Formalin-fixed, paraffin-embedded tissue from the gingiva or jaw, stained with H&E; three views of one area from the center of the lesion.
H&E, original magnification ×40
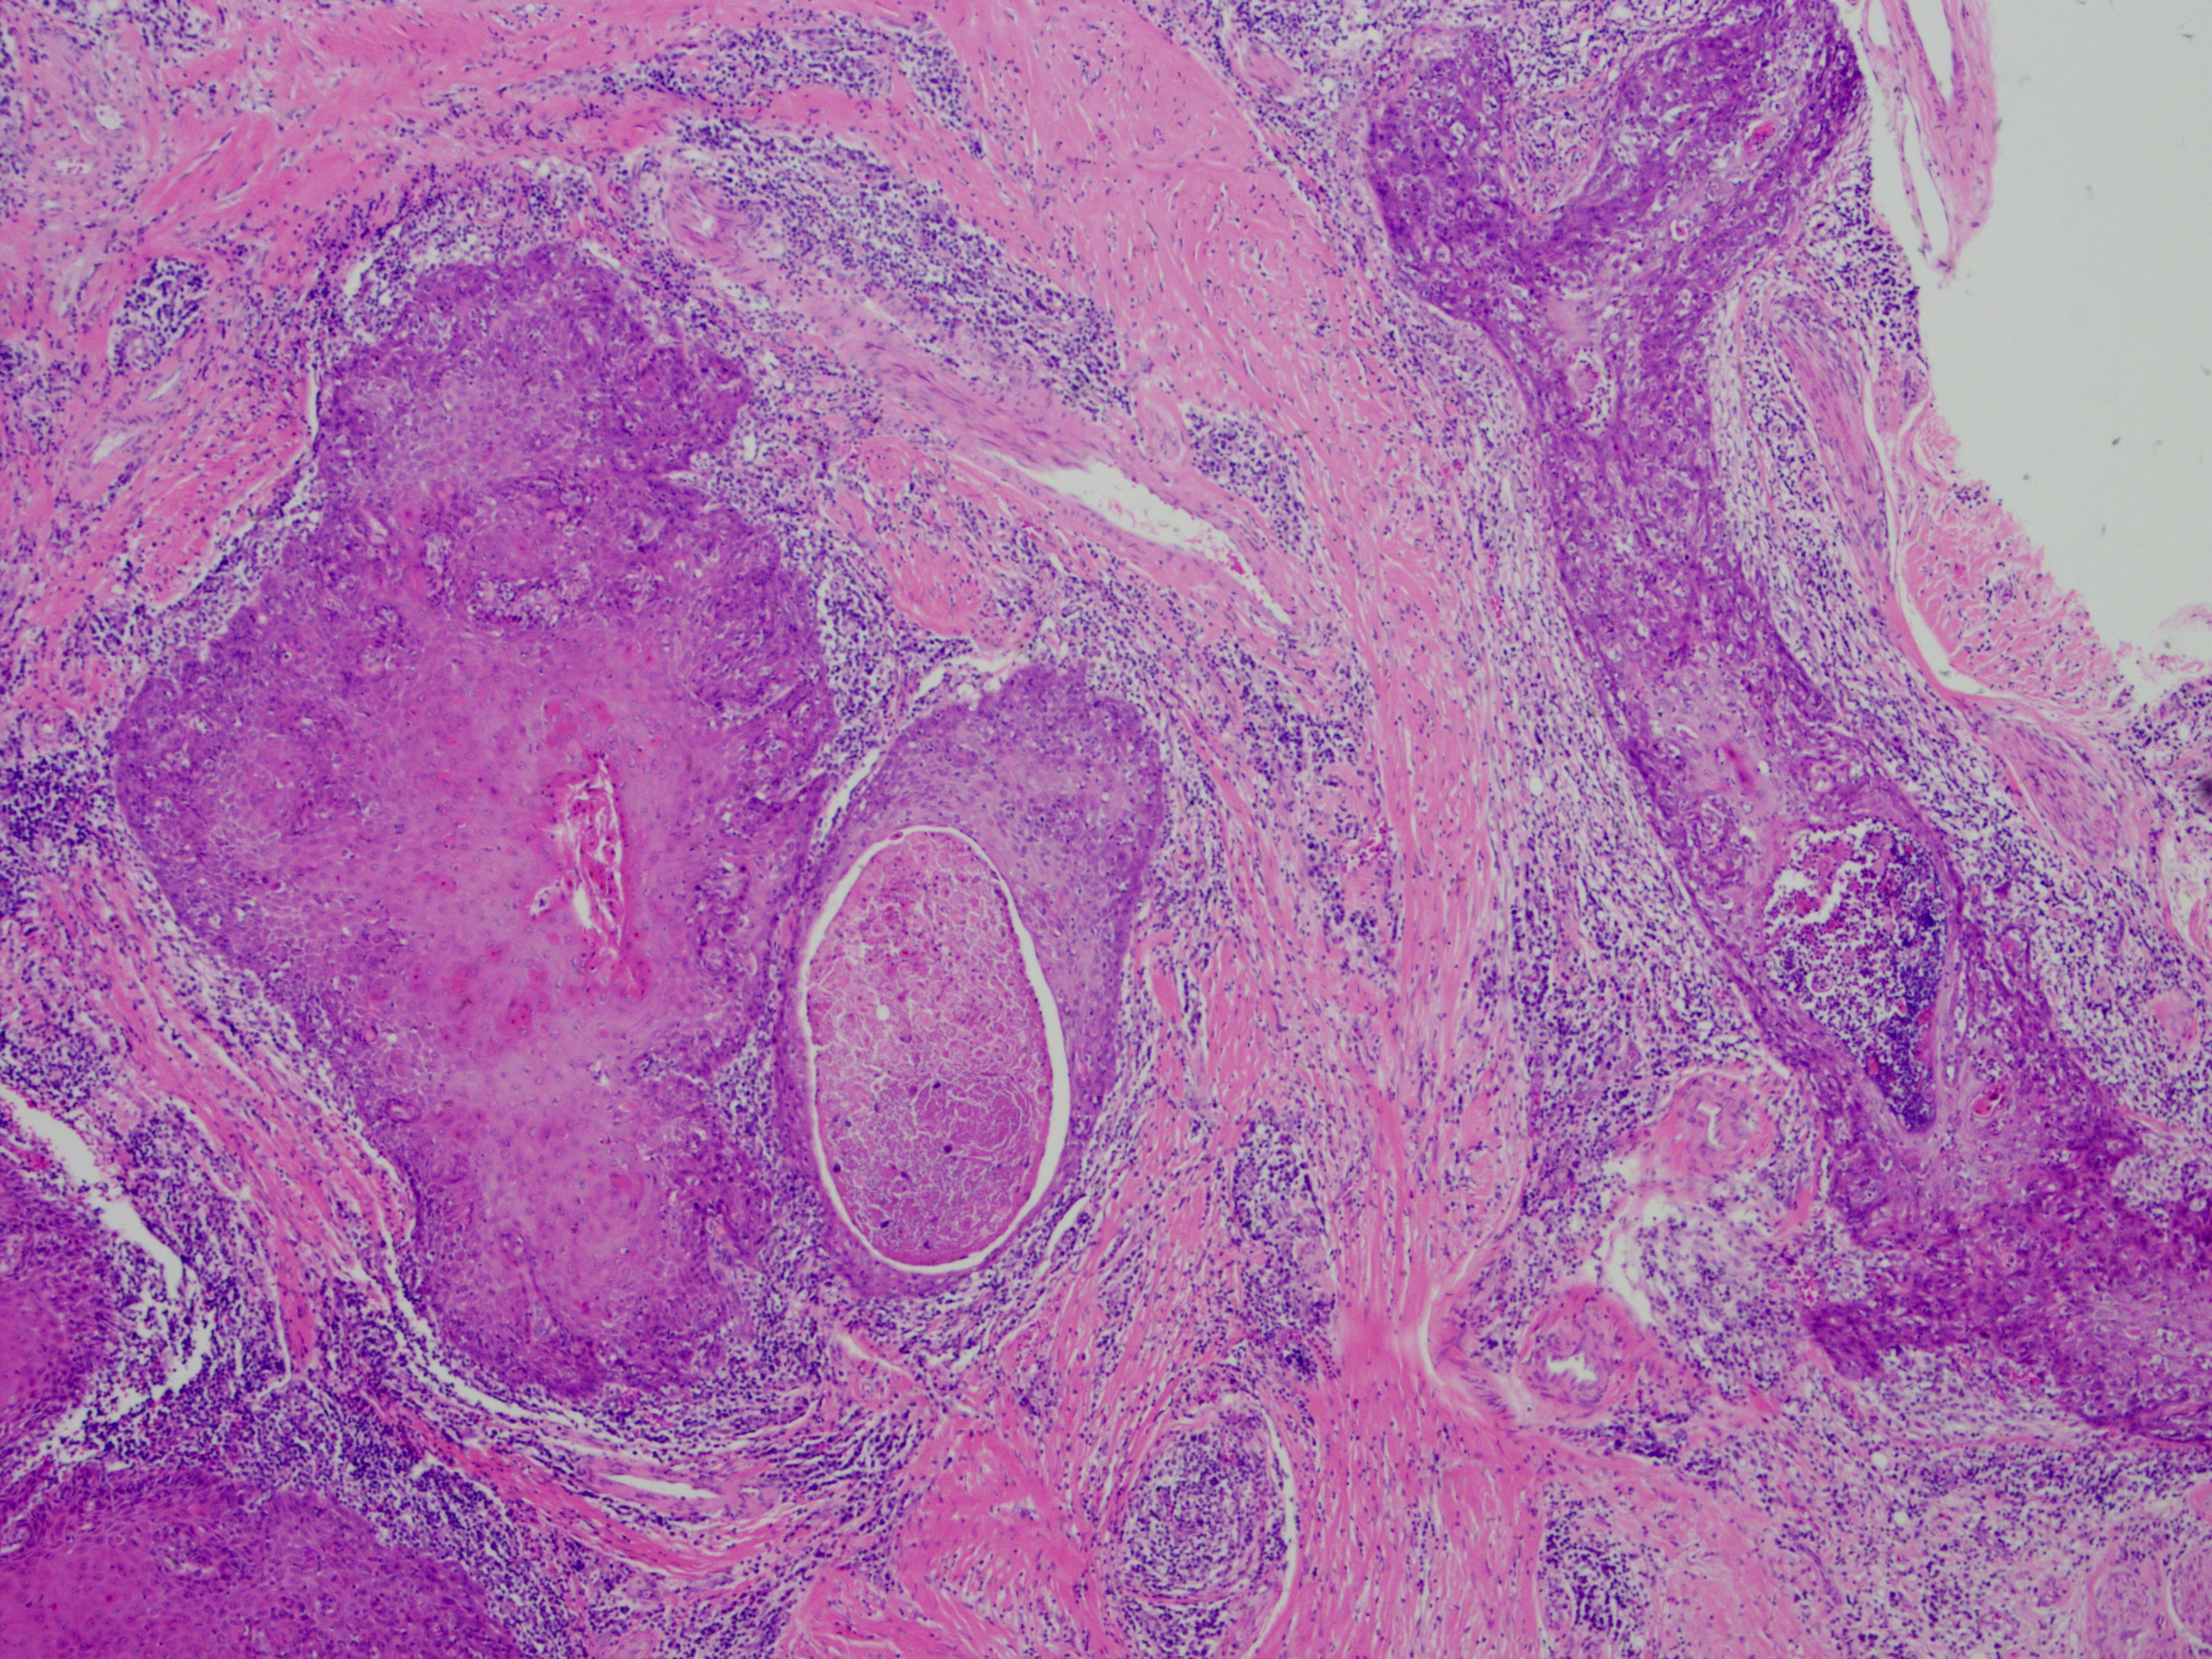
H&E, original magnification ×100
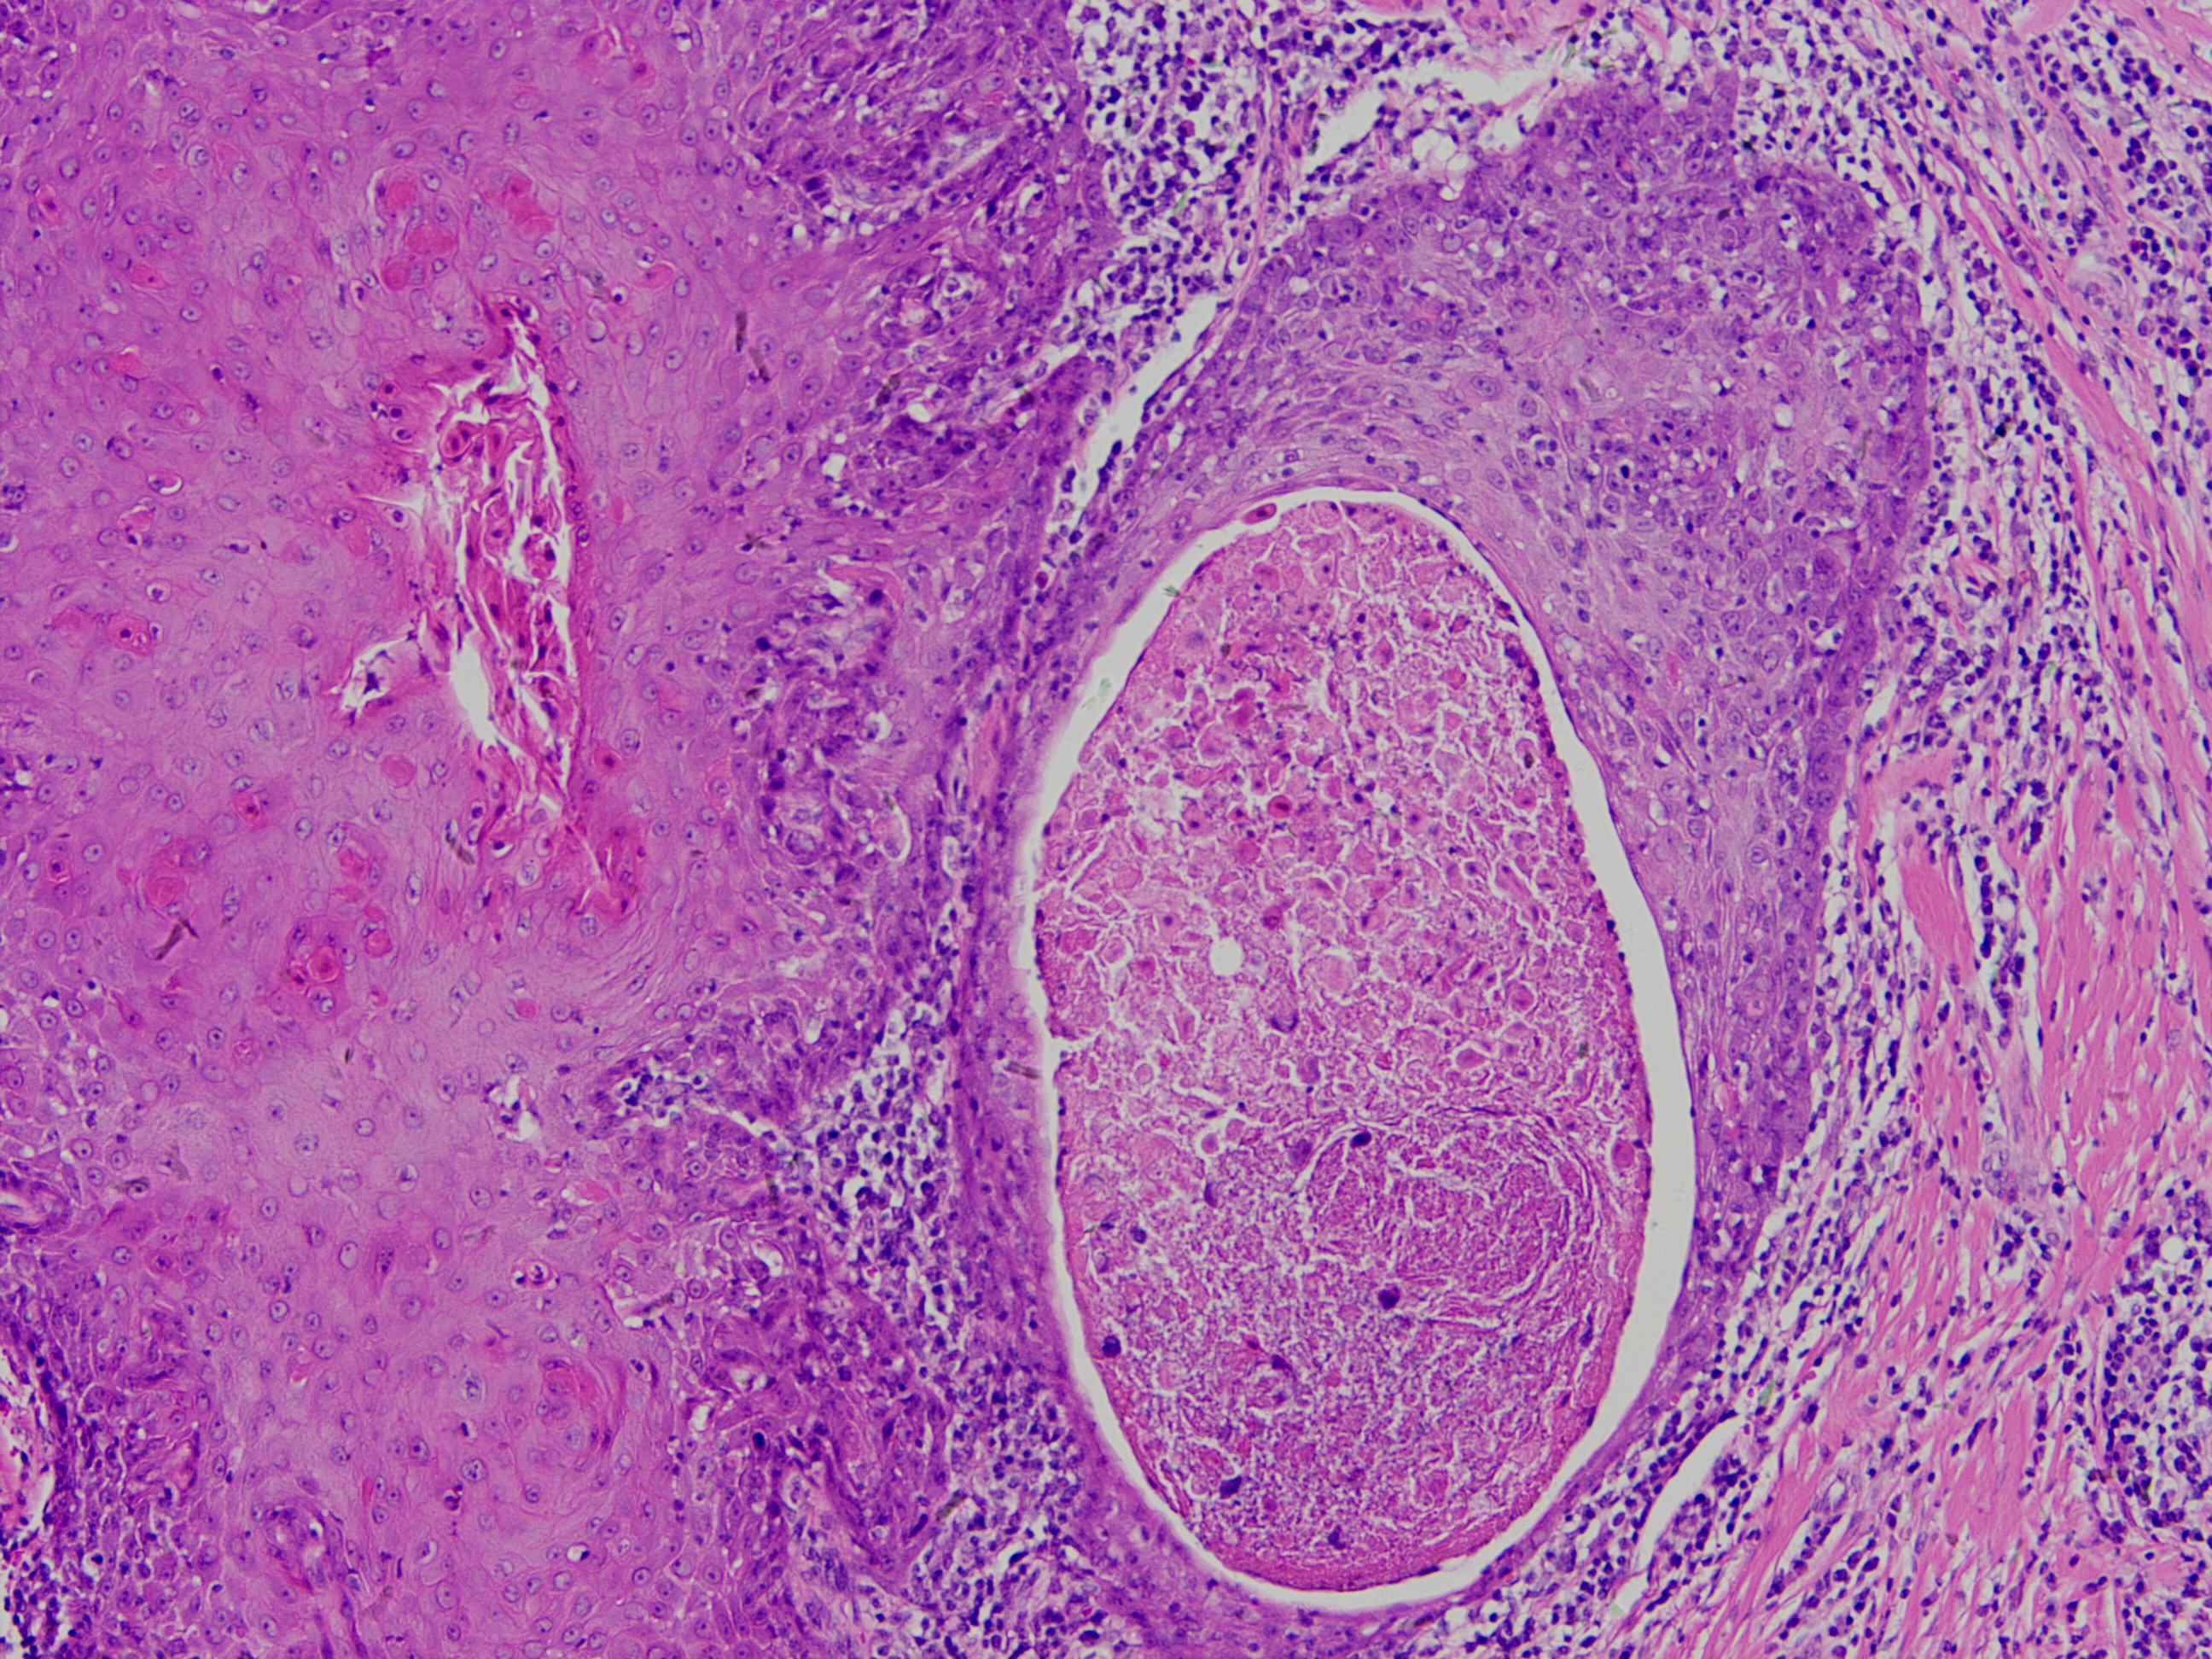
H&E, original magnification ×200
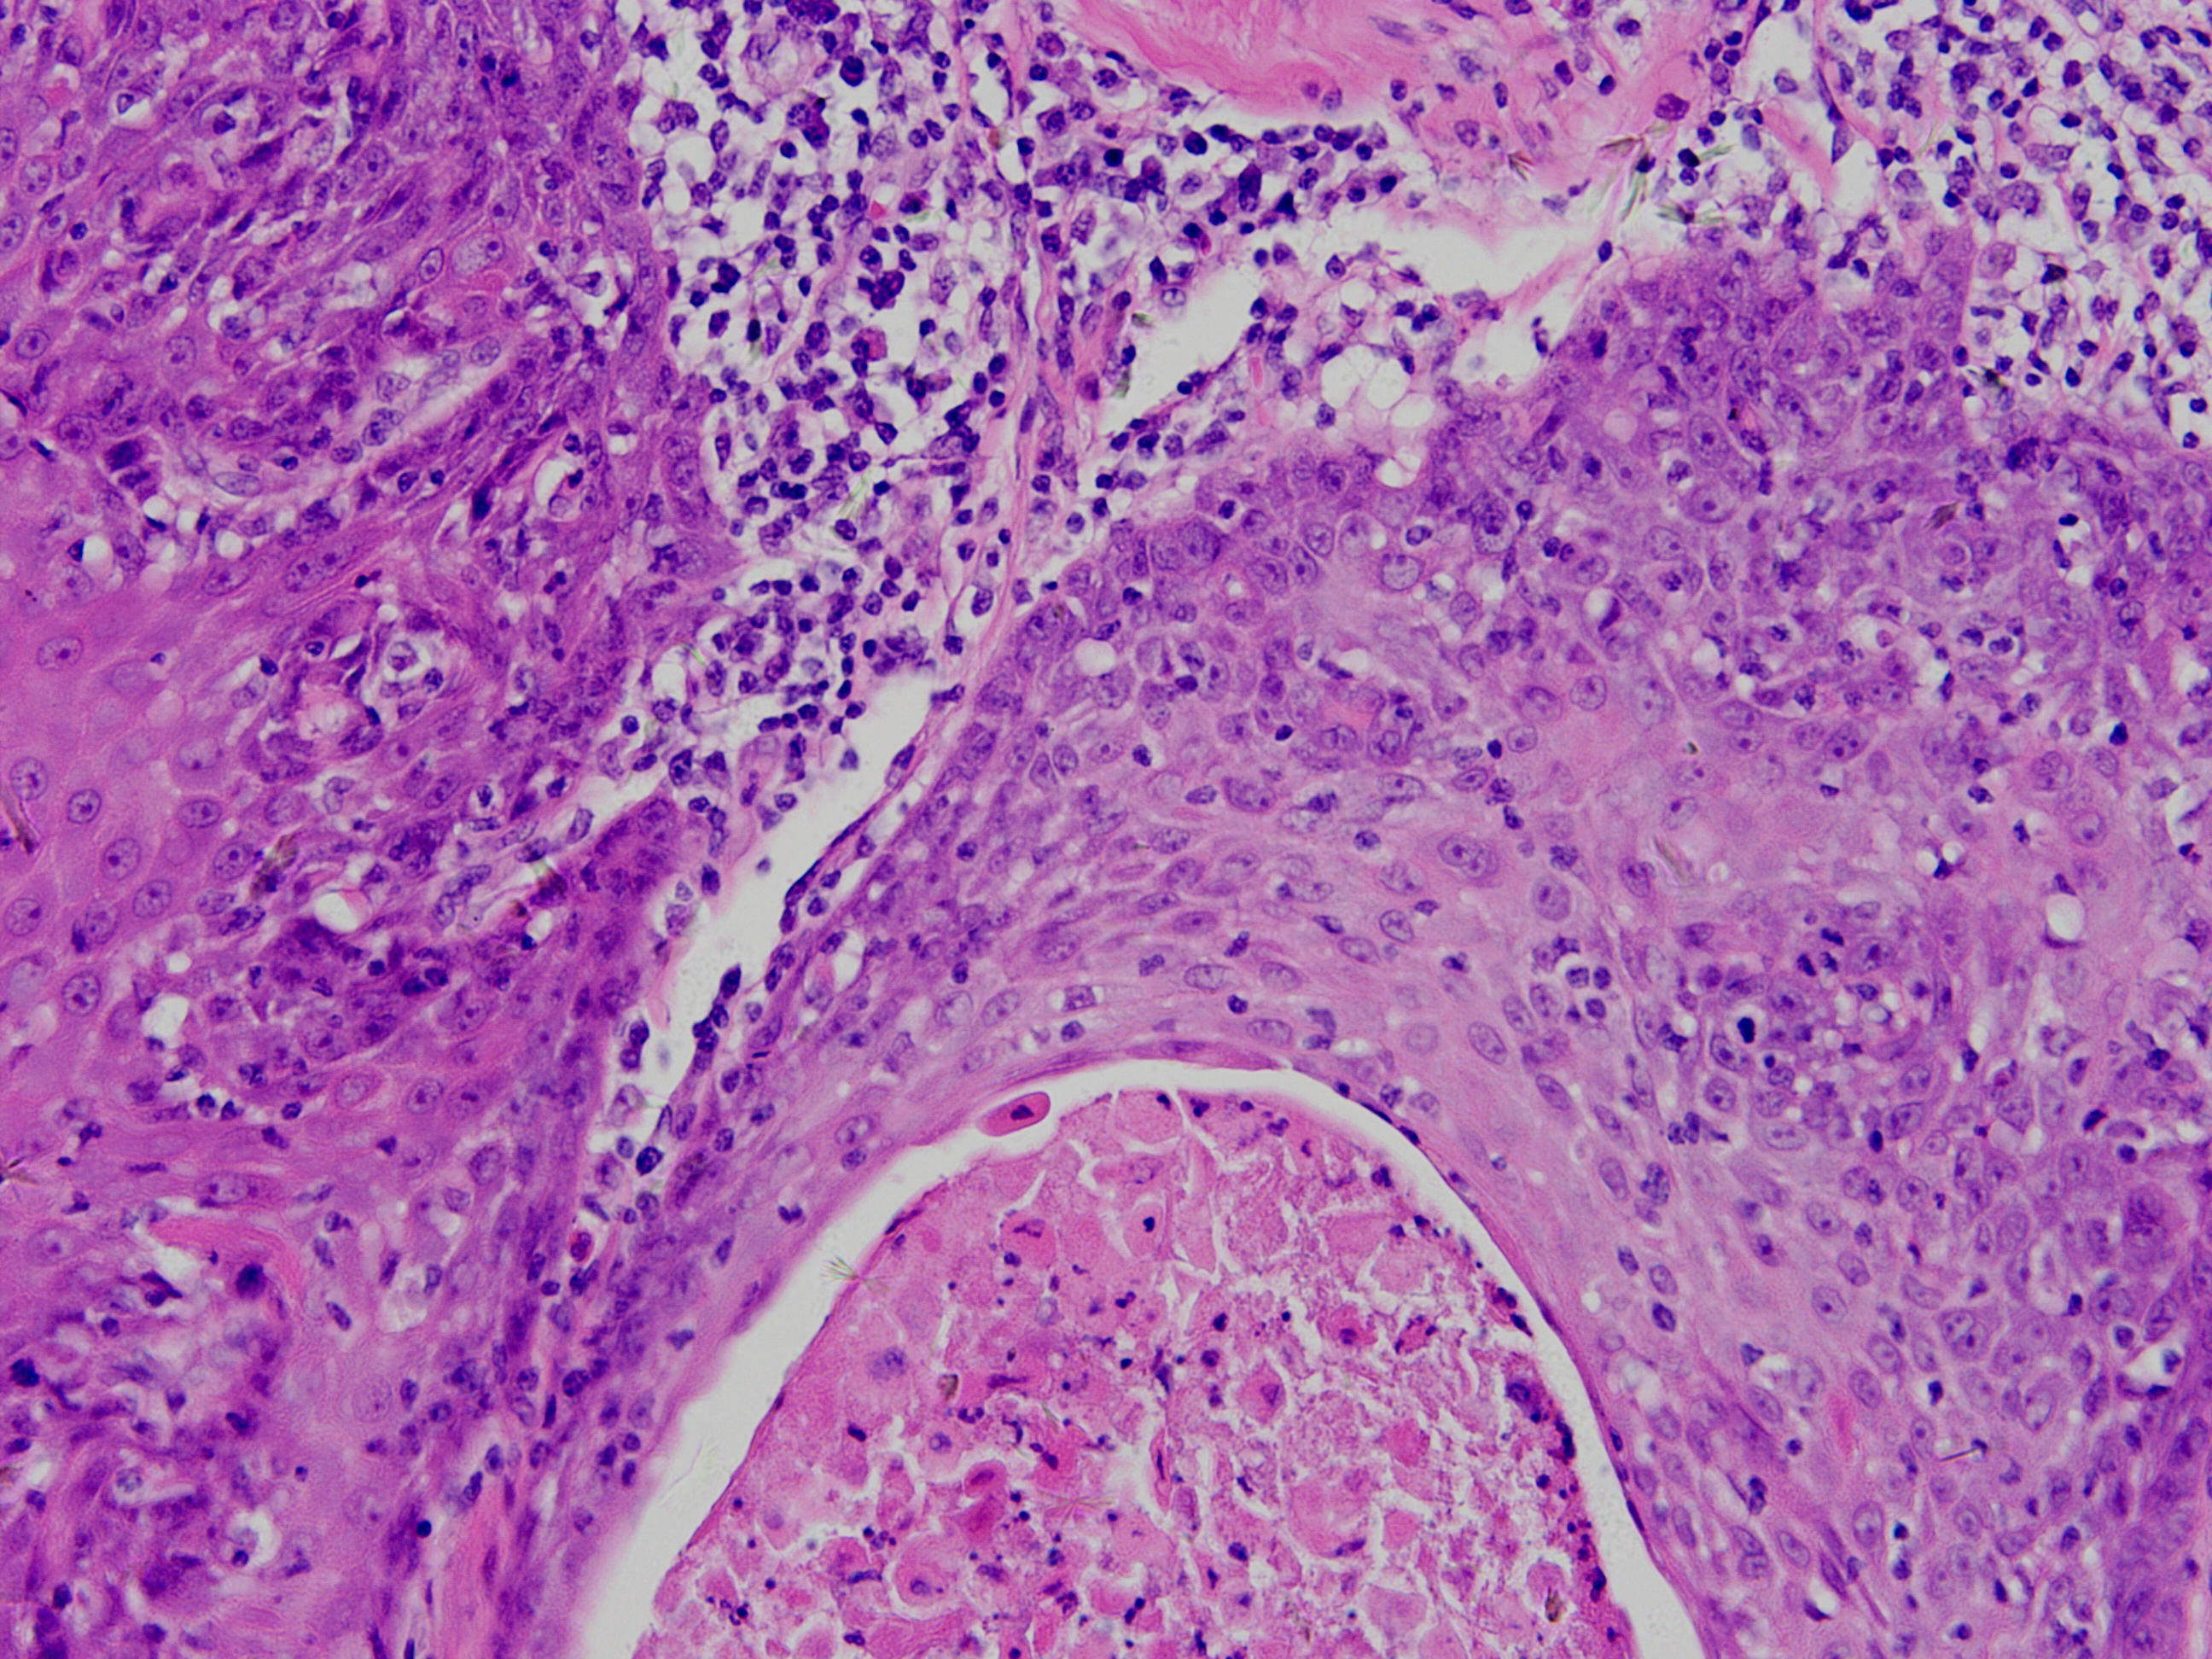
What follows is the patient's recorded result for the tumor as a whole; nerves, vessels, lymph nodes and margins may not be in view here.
The tumor was diagnosed as moderately differentiated oral squamous cell carcinoma. The record shows no vascular invasion or perineural invasion. The surgical margin was recorded as negative.